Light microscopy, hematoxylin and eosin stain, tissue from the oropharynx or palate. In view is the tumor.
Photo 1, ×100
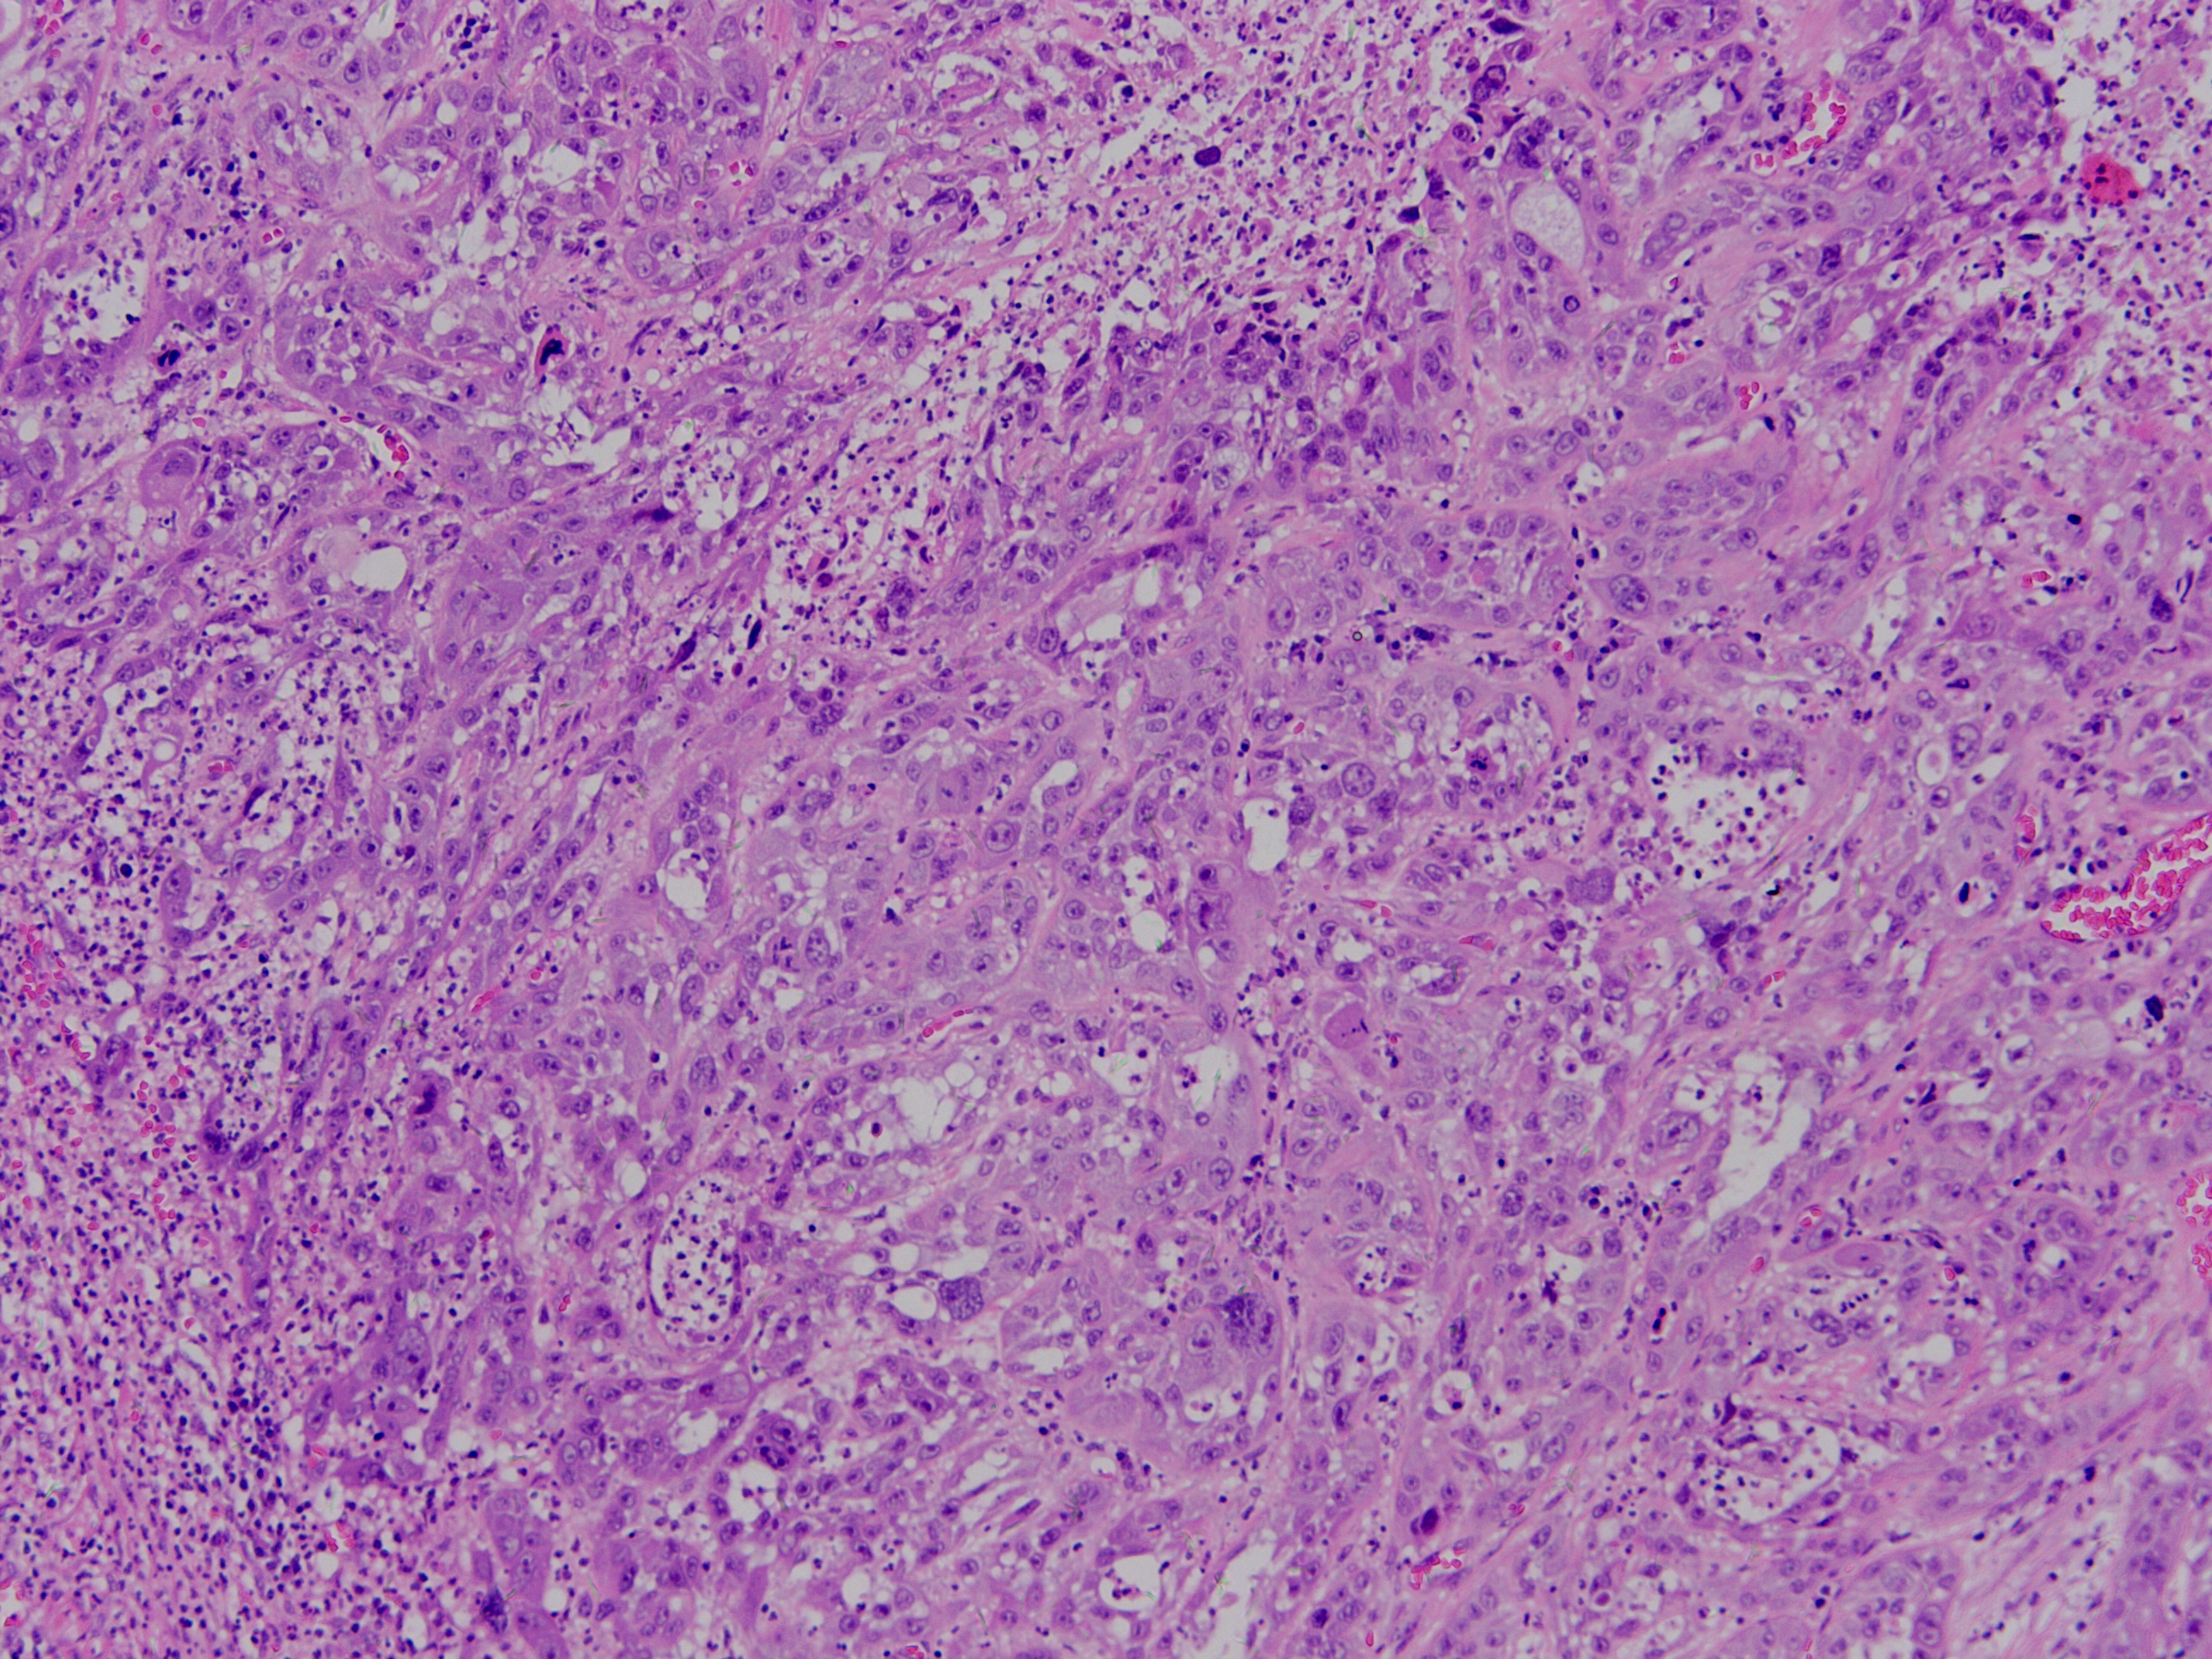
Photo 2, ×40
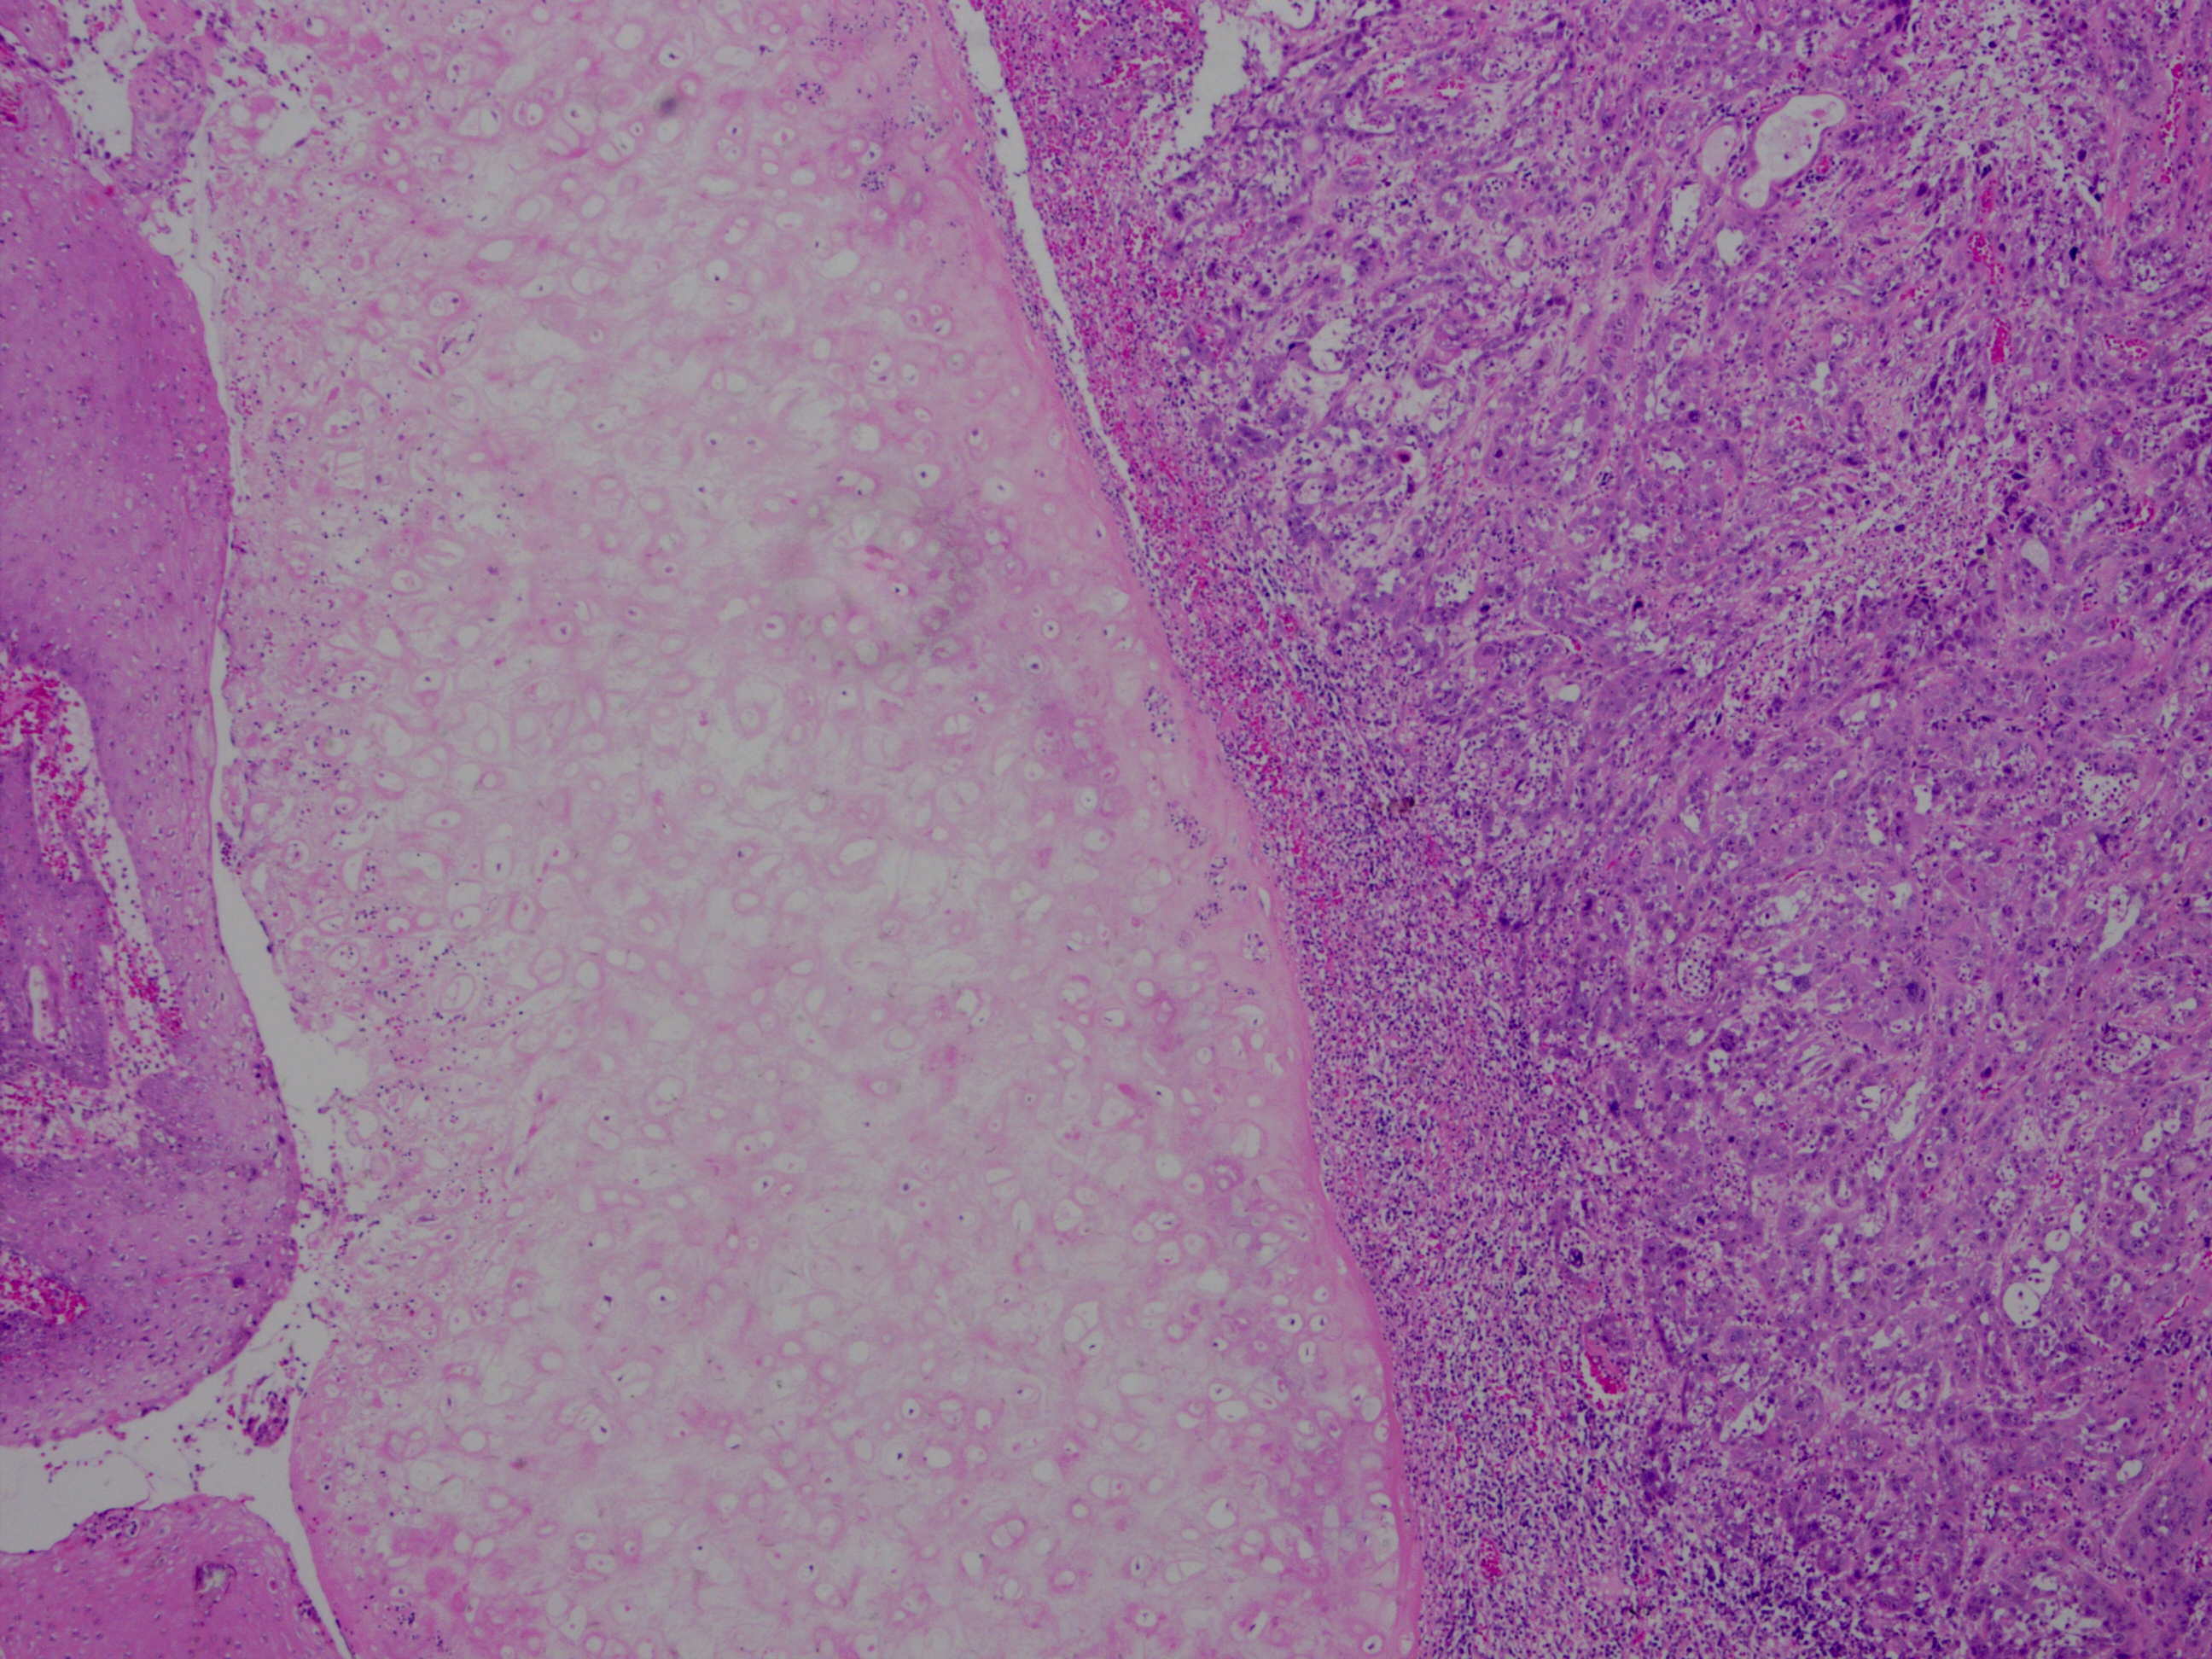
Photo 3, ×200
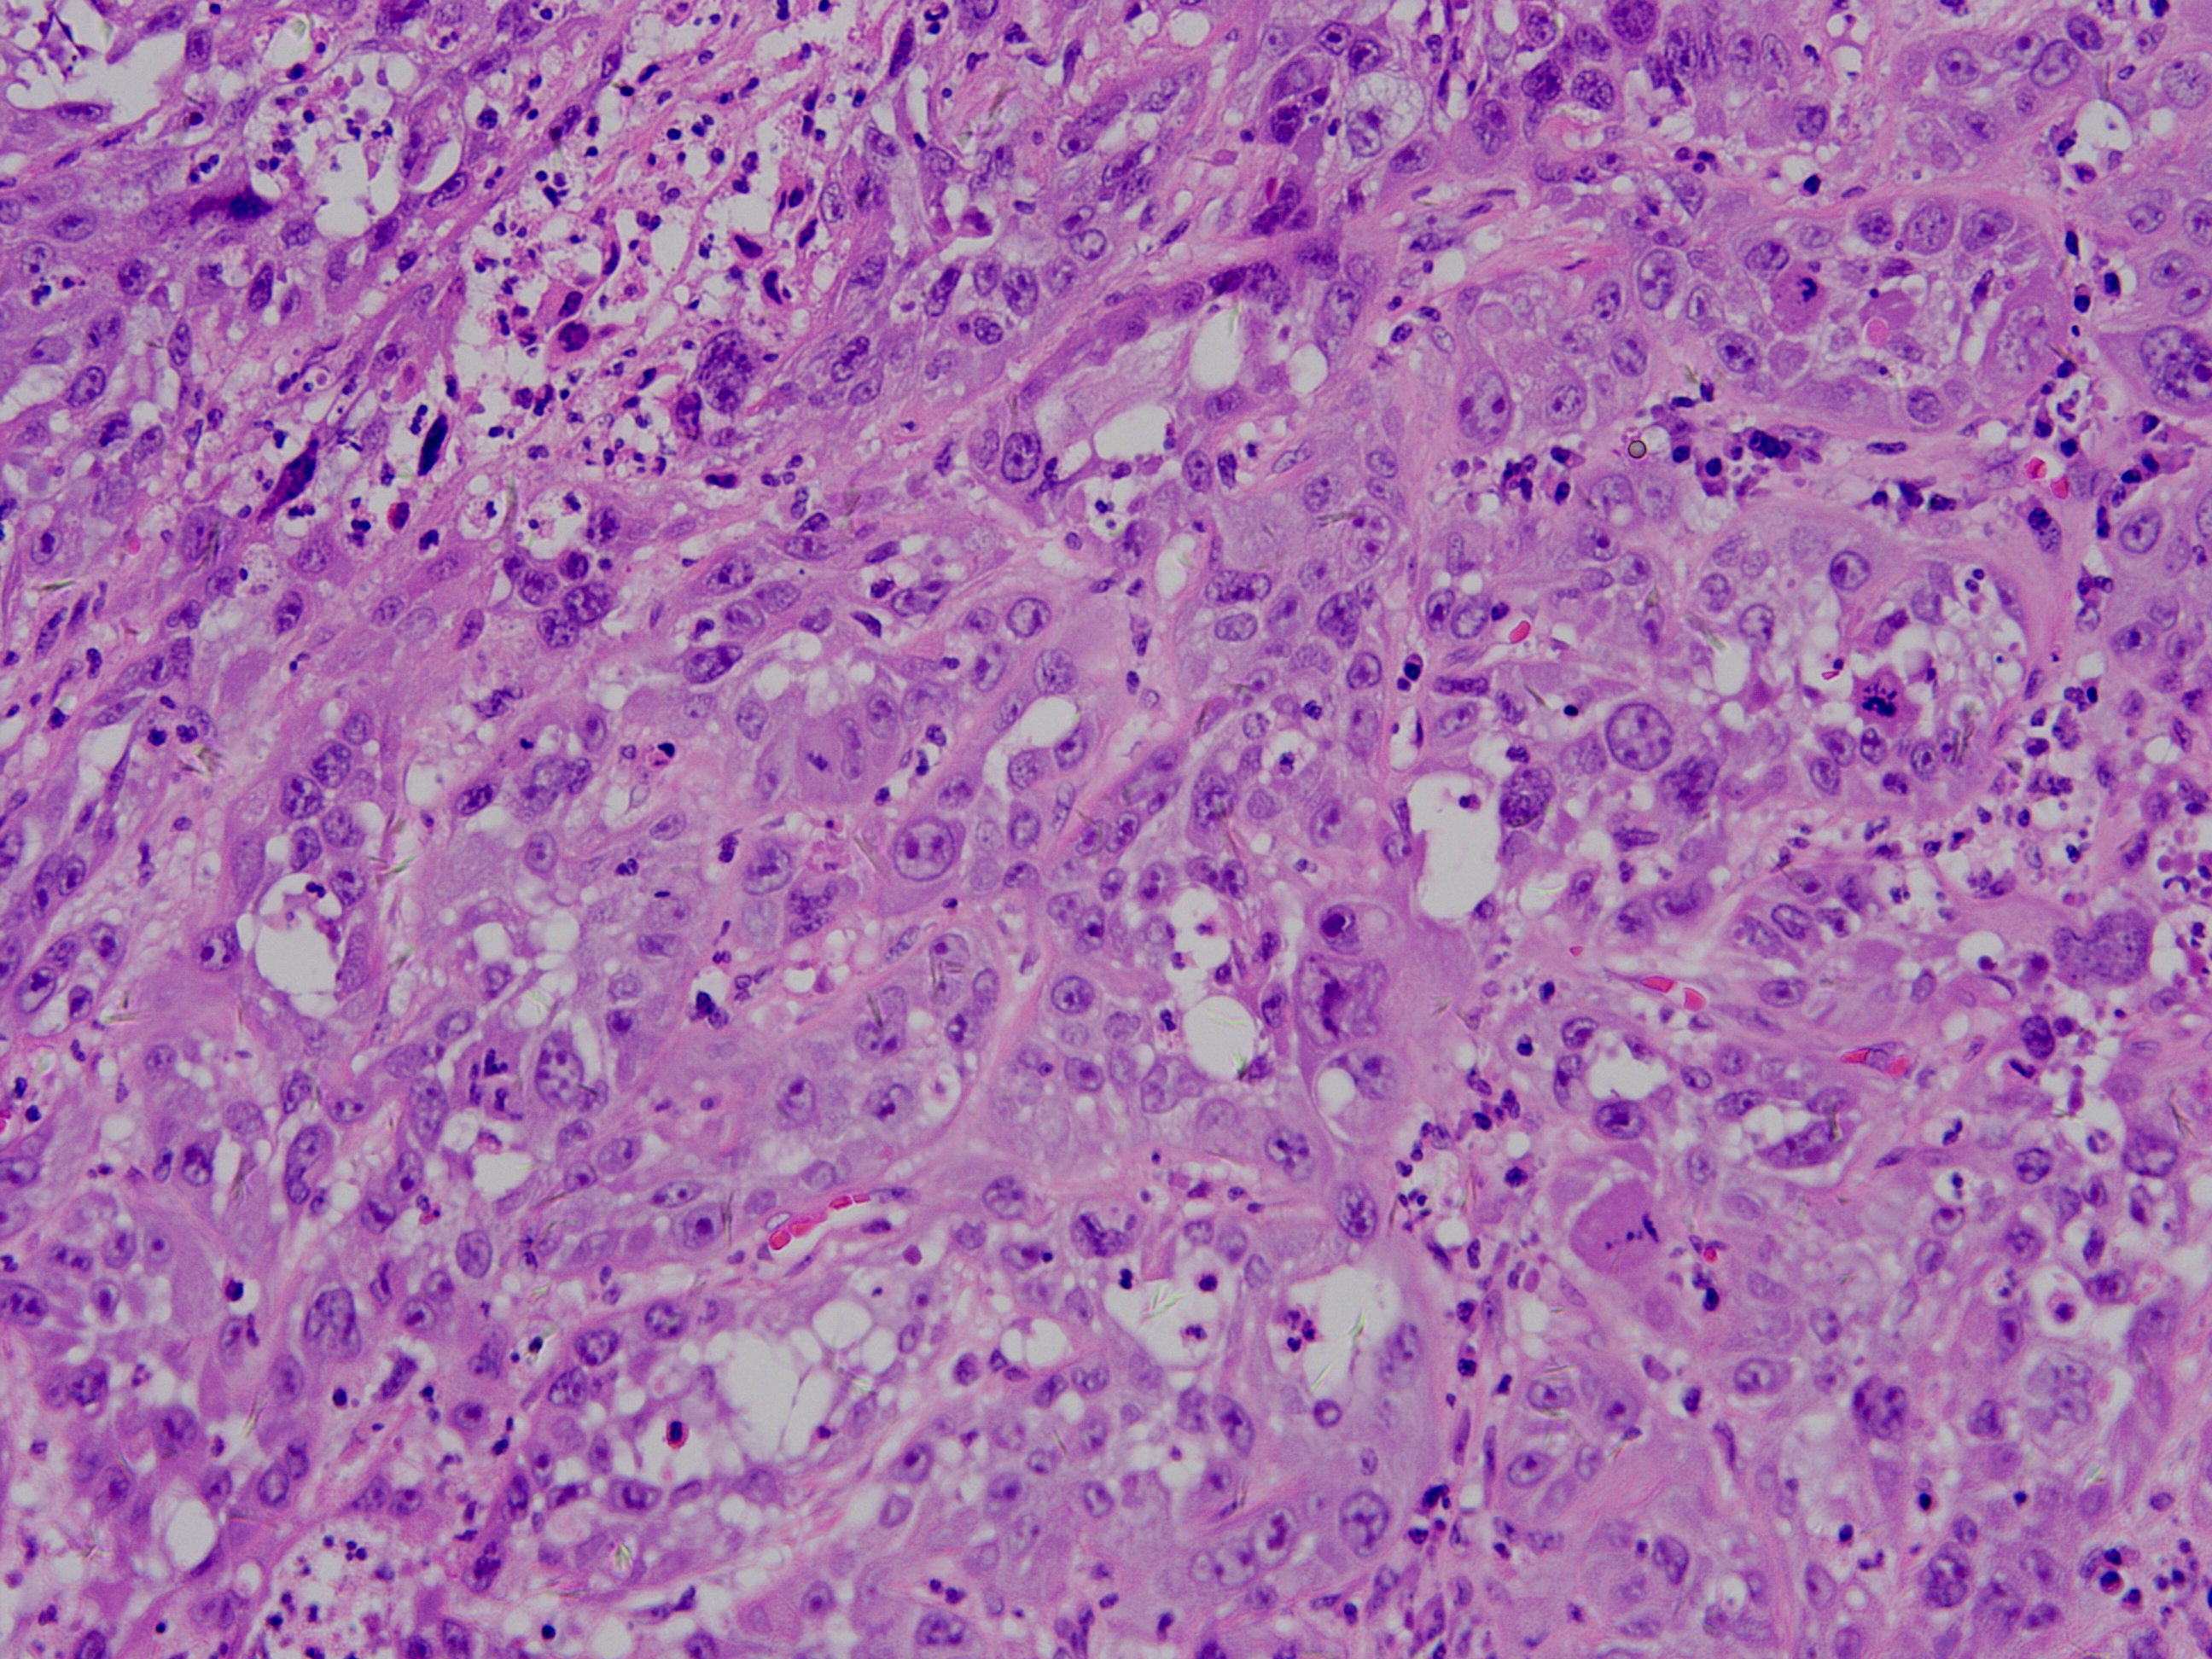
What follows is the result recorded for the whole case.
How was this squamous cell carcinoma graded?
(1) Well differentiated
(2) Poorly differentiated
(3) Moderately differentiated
Answer: (2) Poorly differentiated.